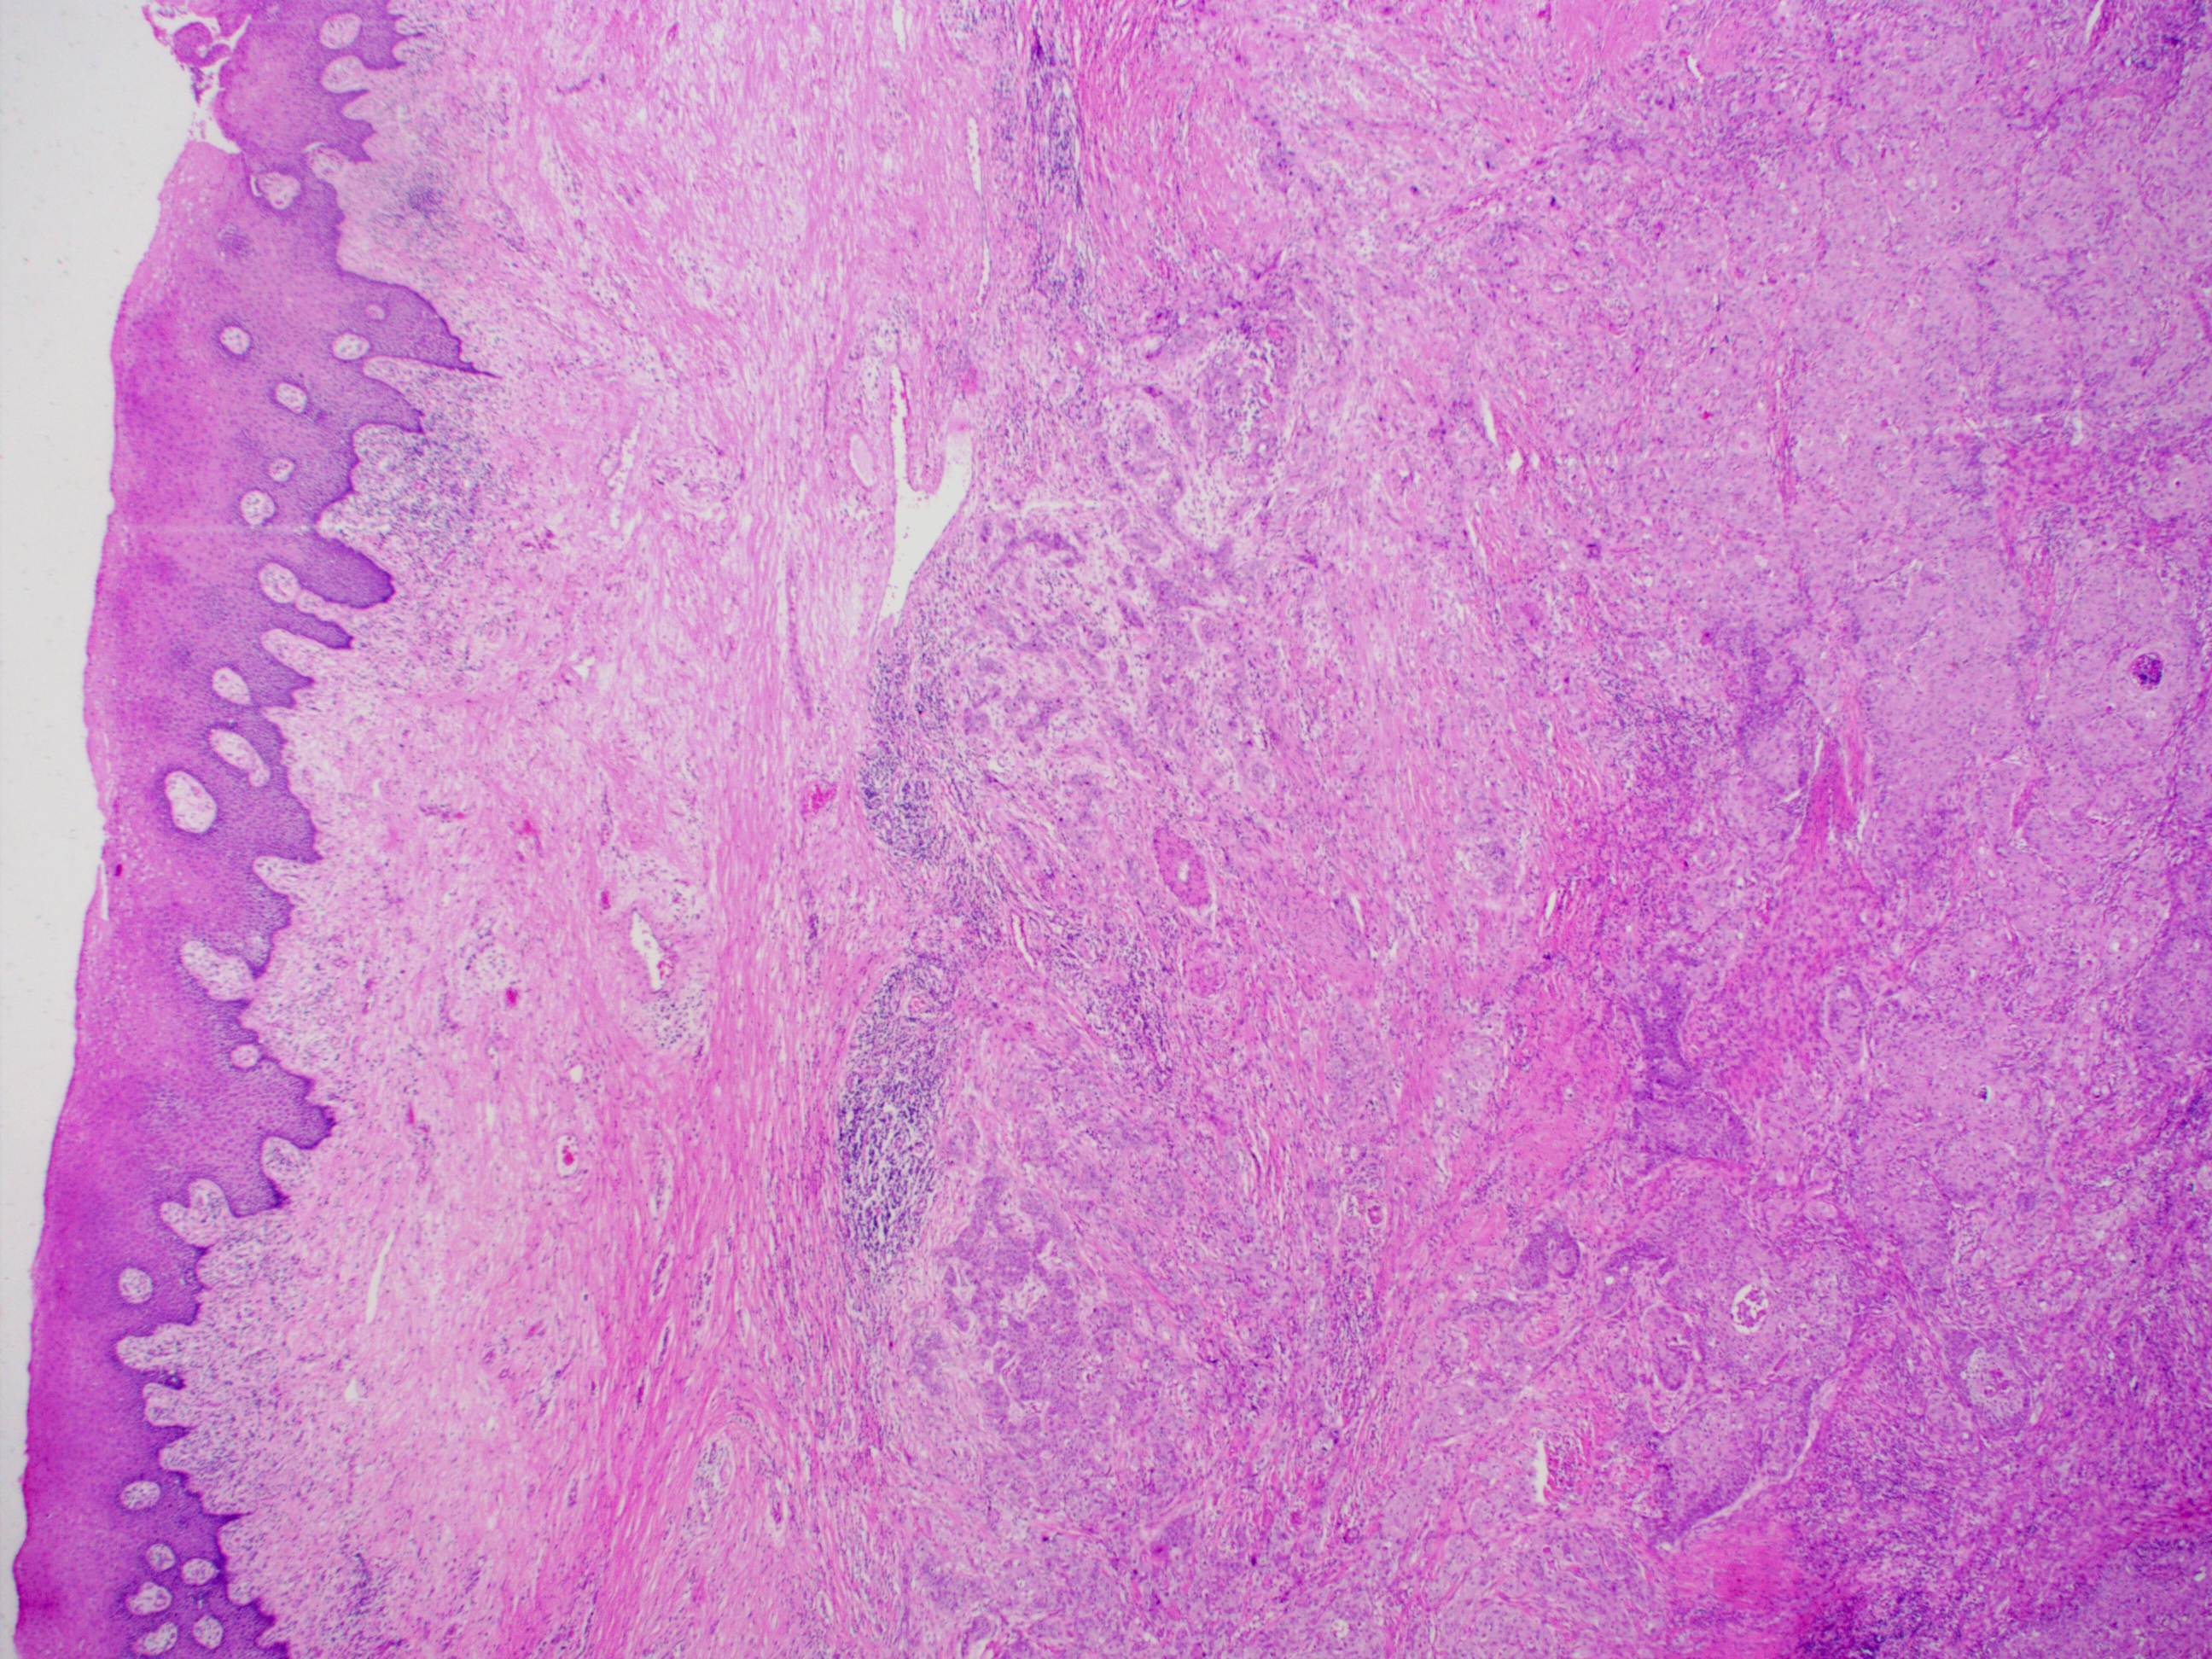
Figure 1. H&E, 2x objective.
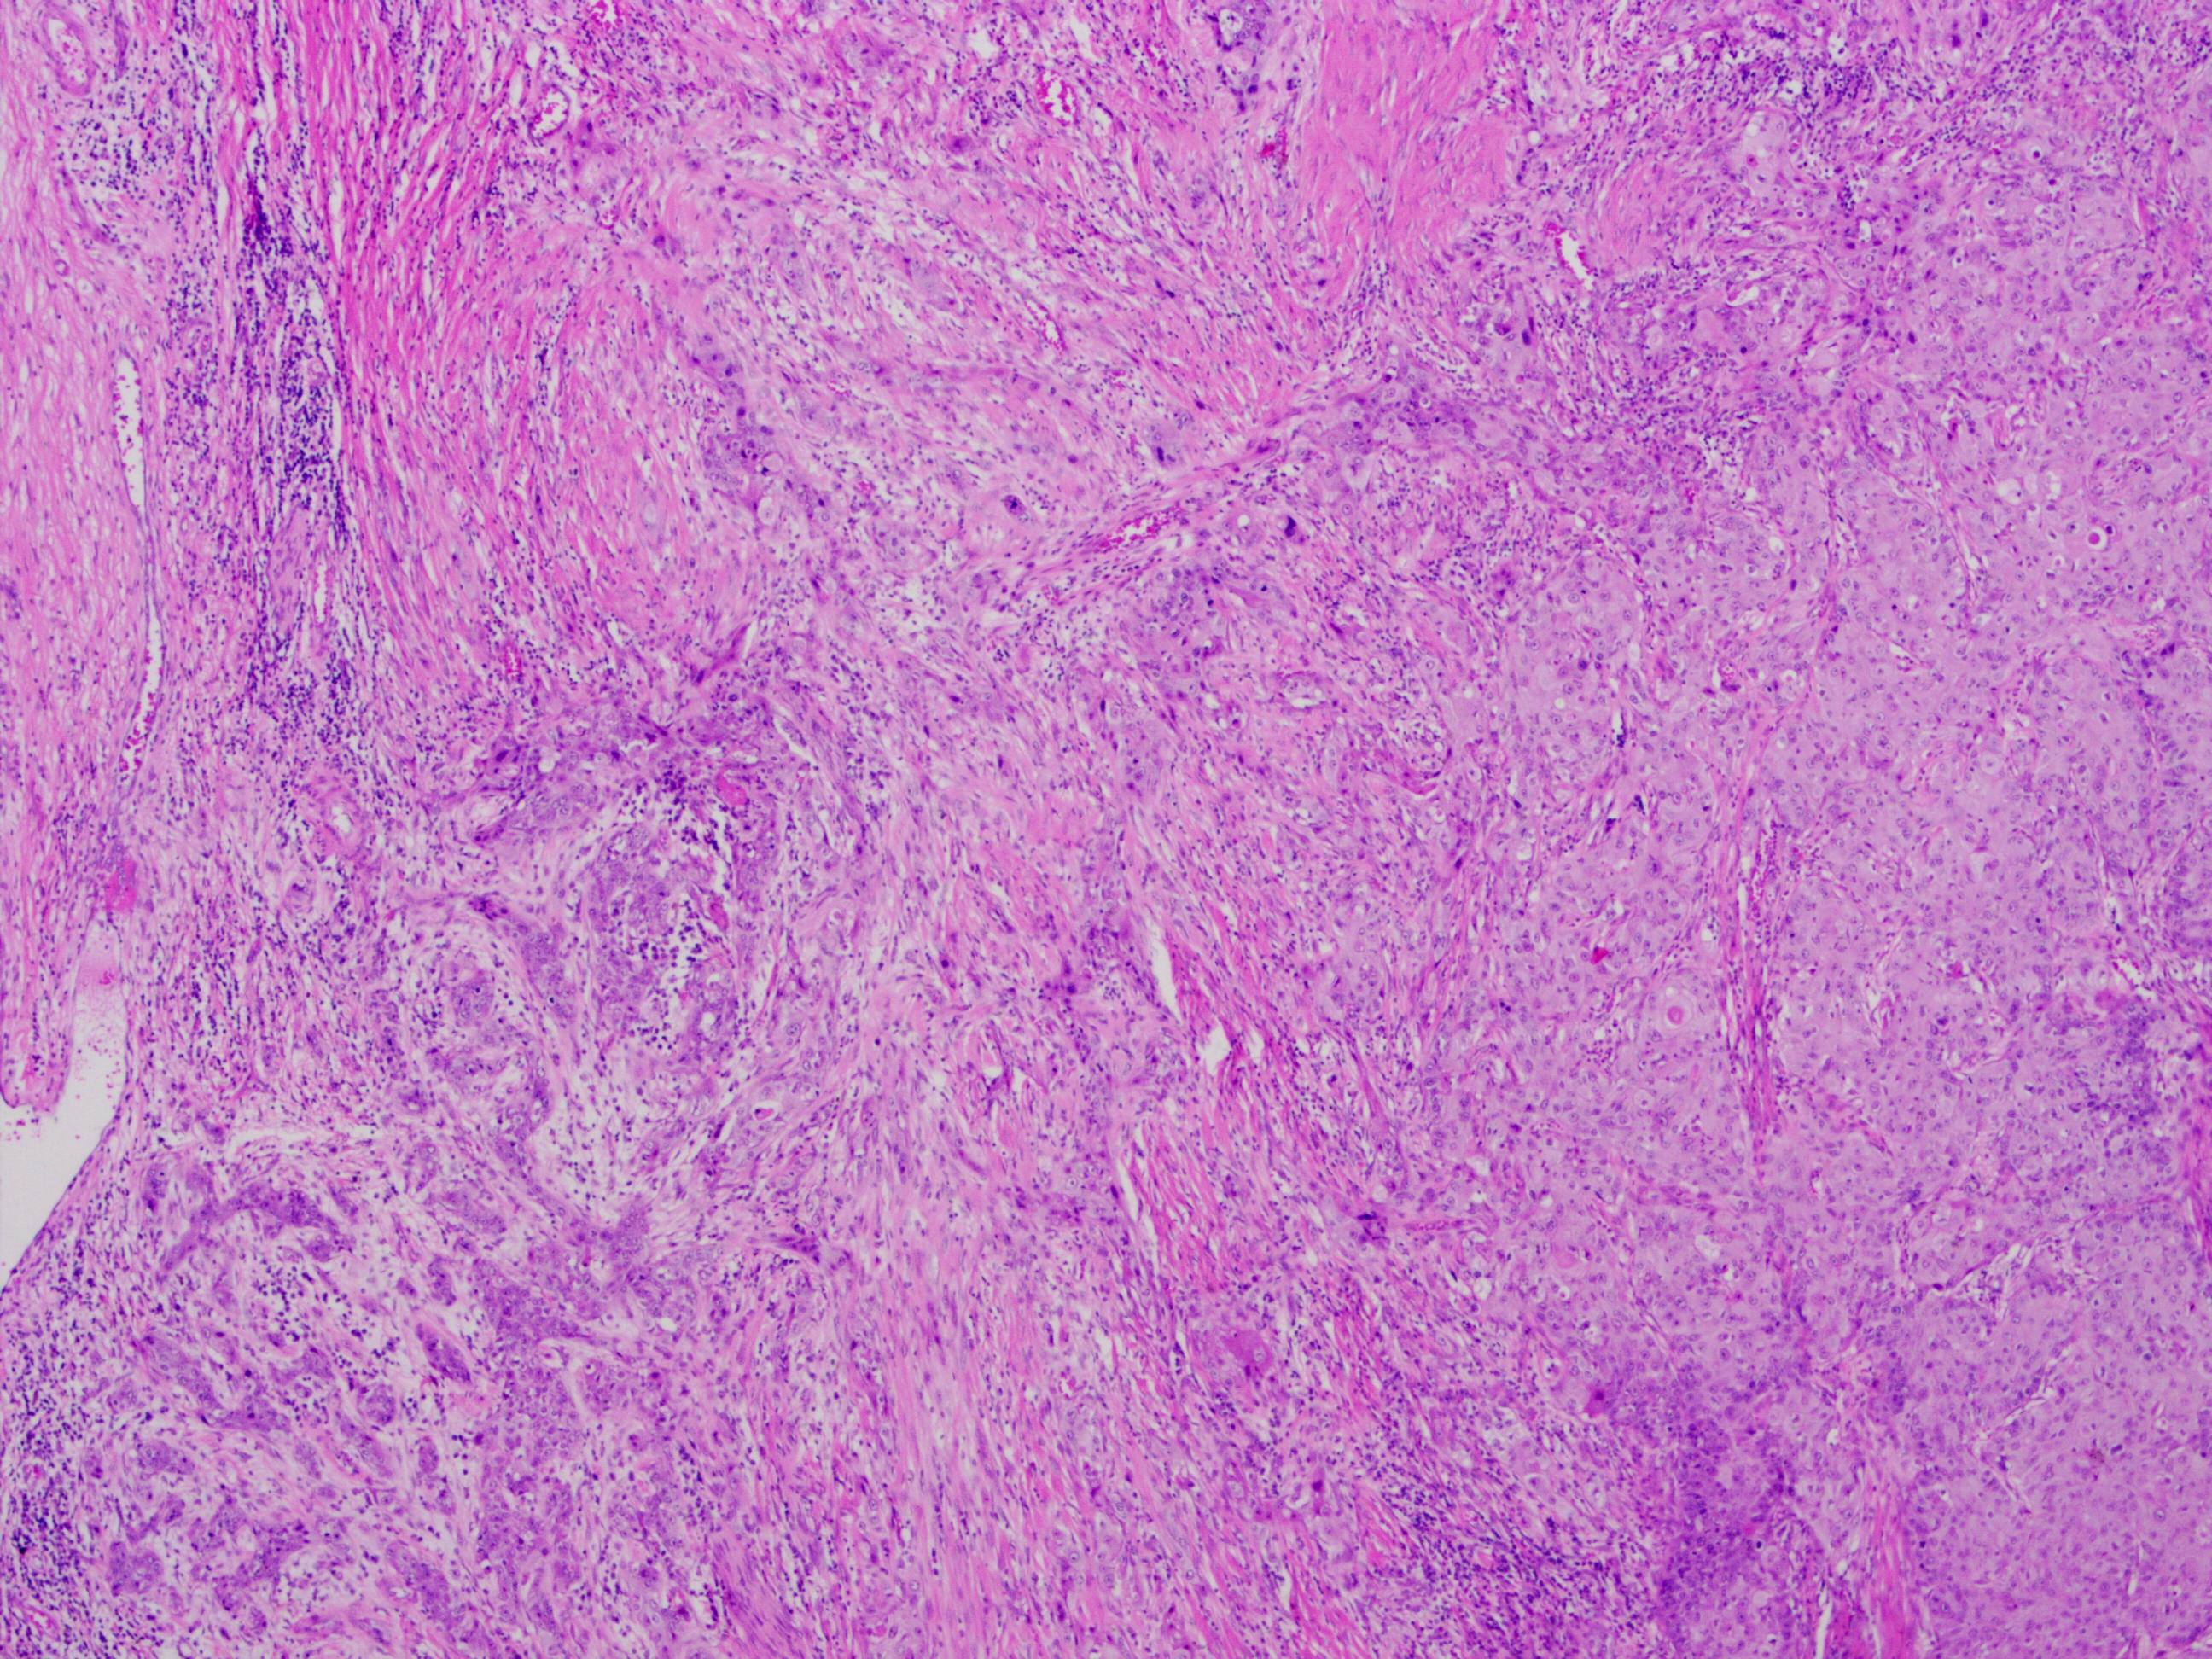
Figure 2. H&E, 4x objective.
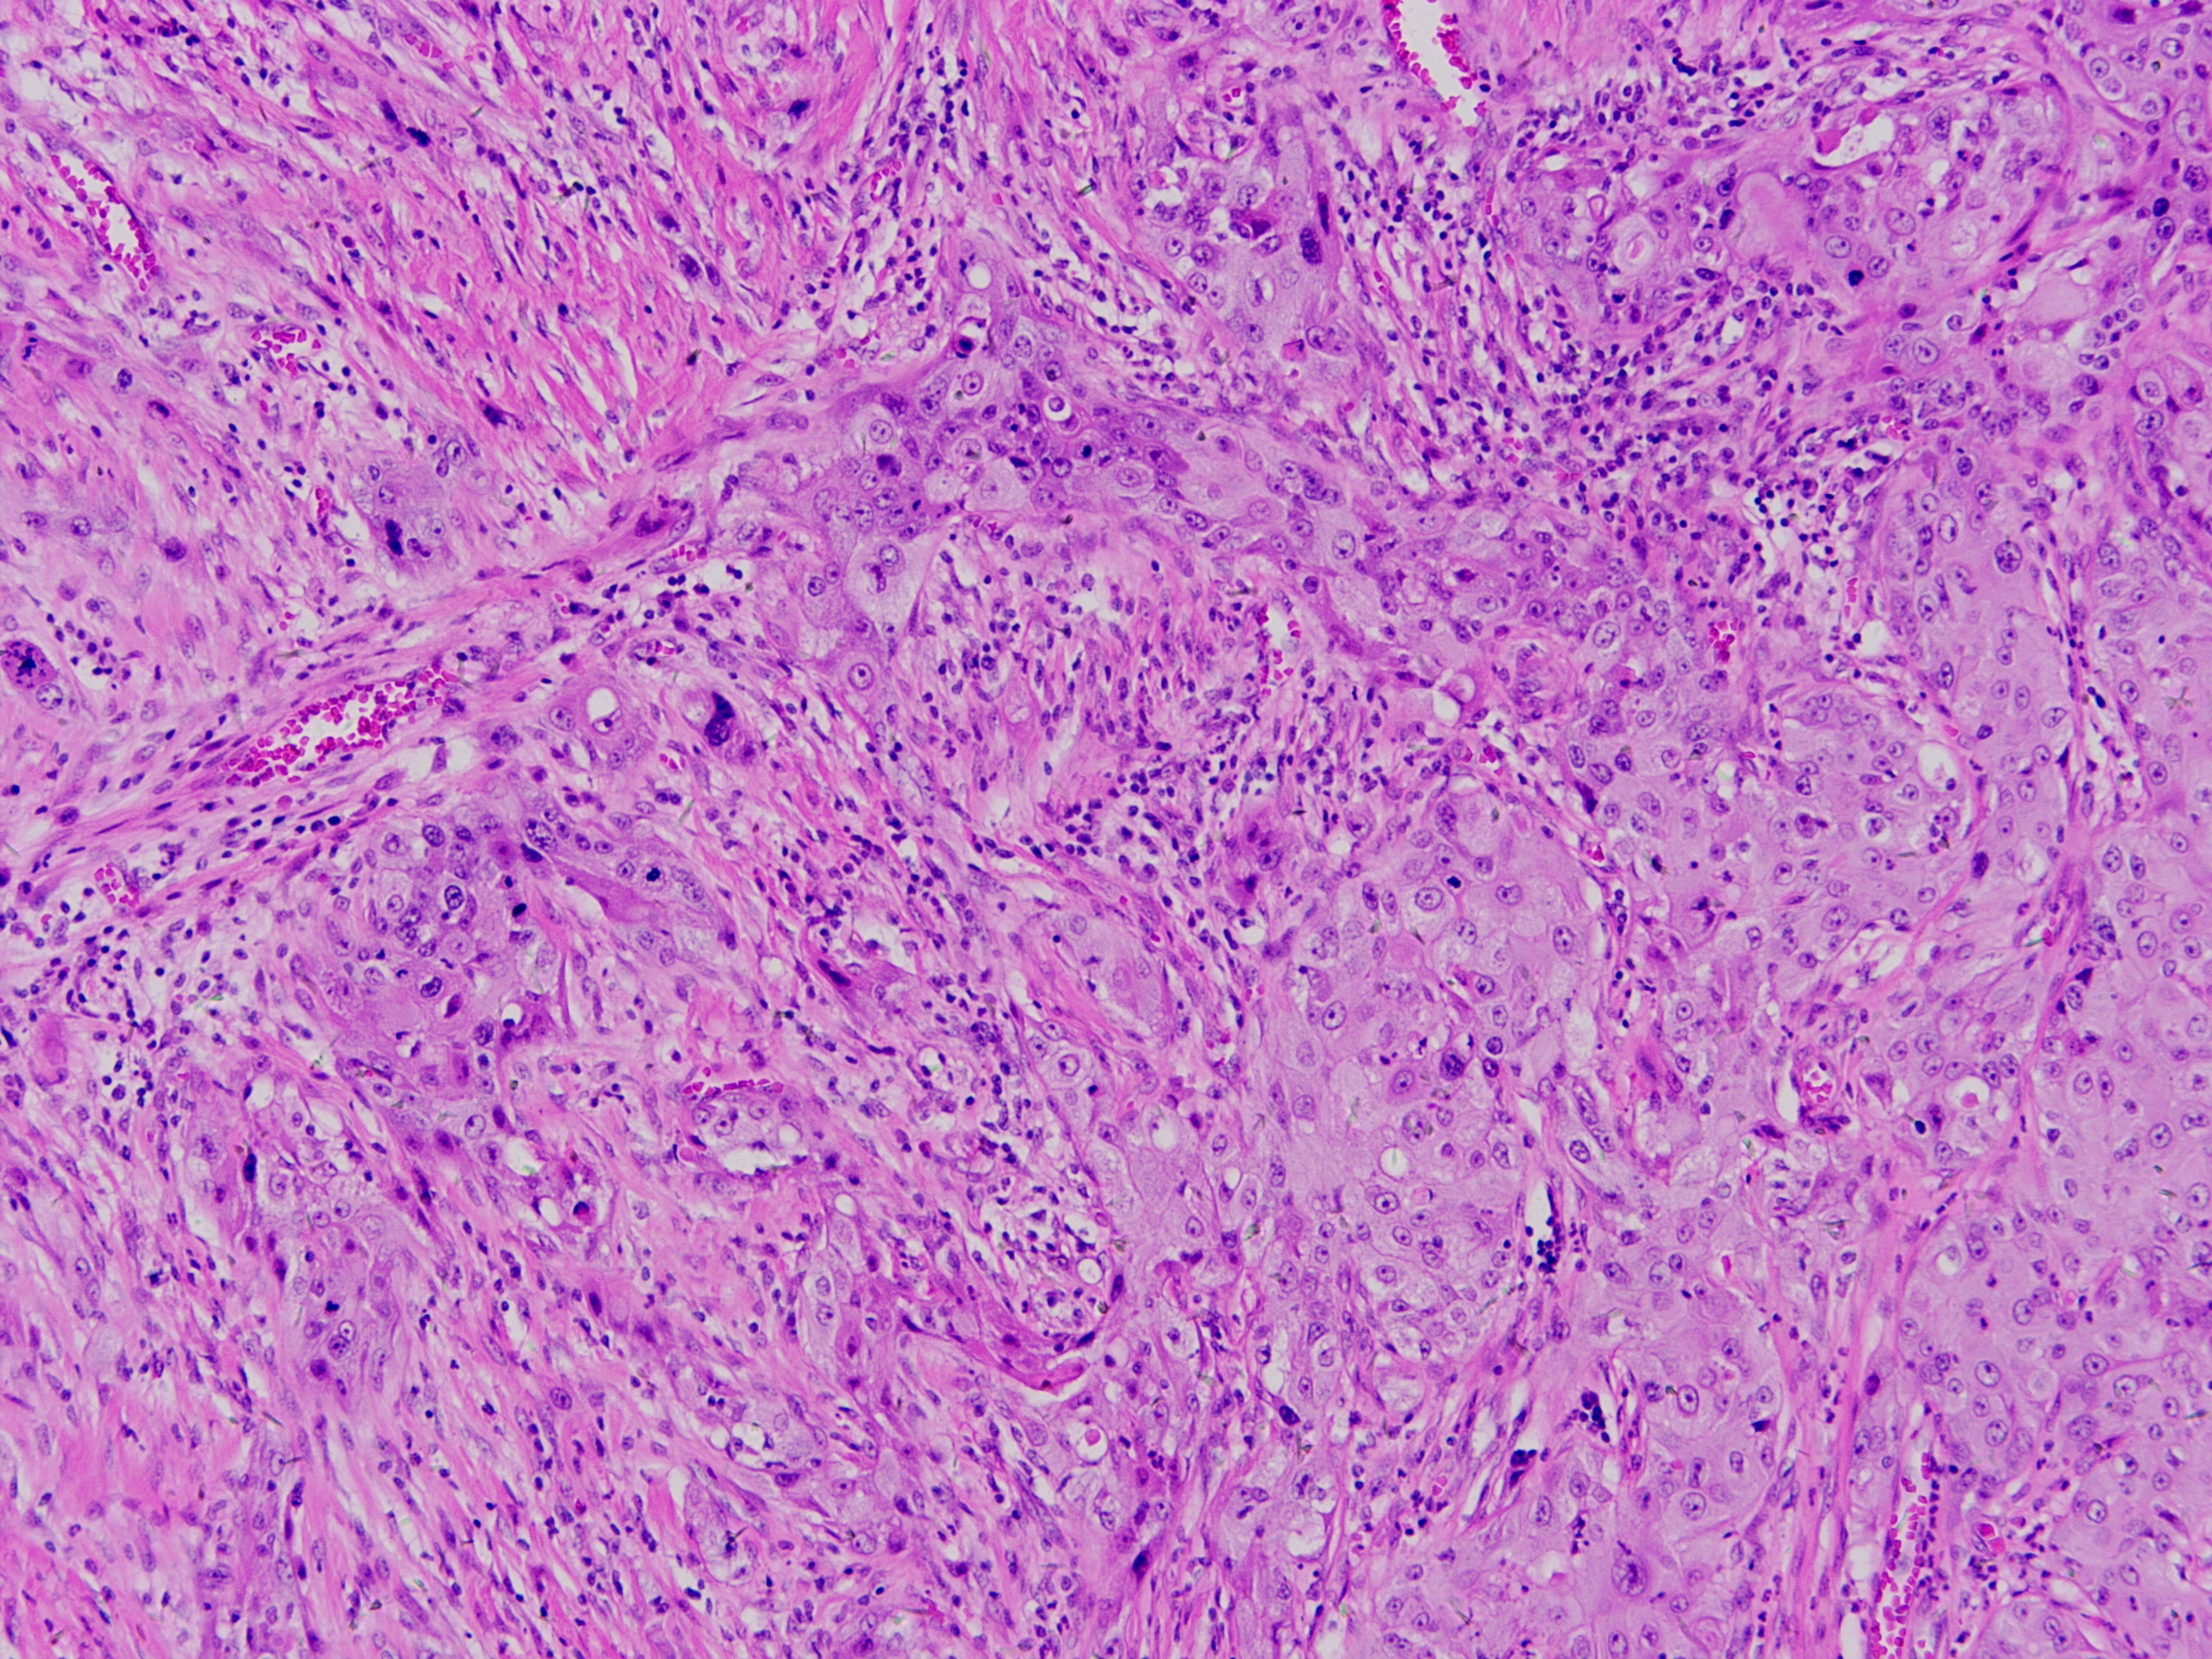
Figure 3. H&E, 10x objective.
Hematoxylin and eosin section from the mouth or throat, with the lesion photographed through the microscope.
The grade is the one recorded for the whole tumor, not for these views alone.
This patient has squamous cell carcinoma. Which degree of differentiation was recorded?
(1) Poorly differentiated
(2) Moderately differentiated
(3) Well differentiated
Moderately differentiated (option 2).